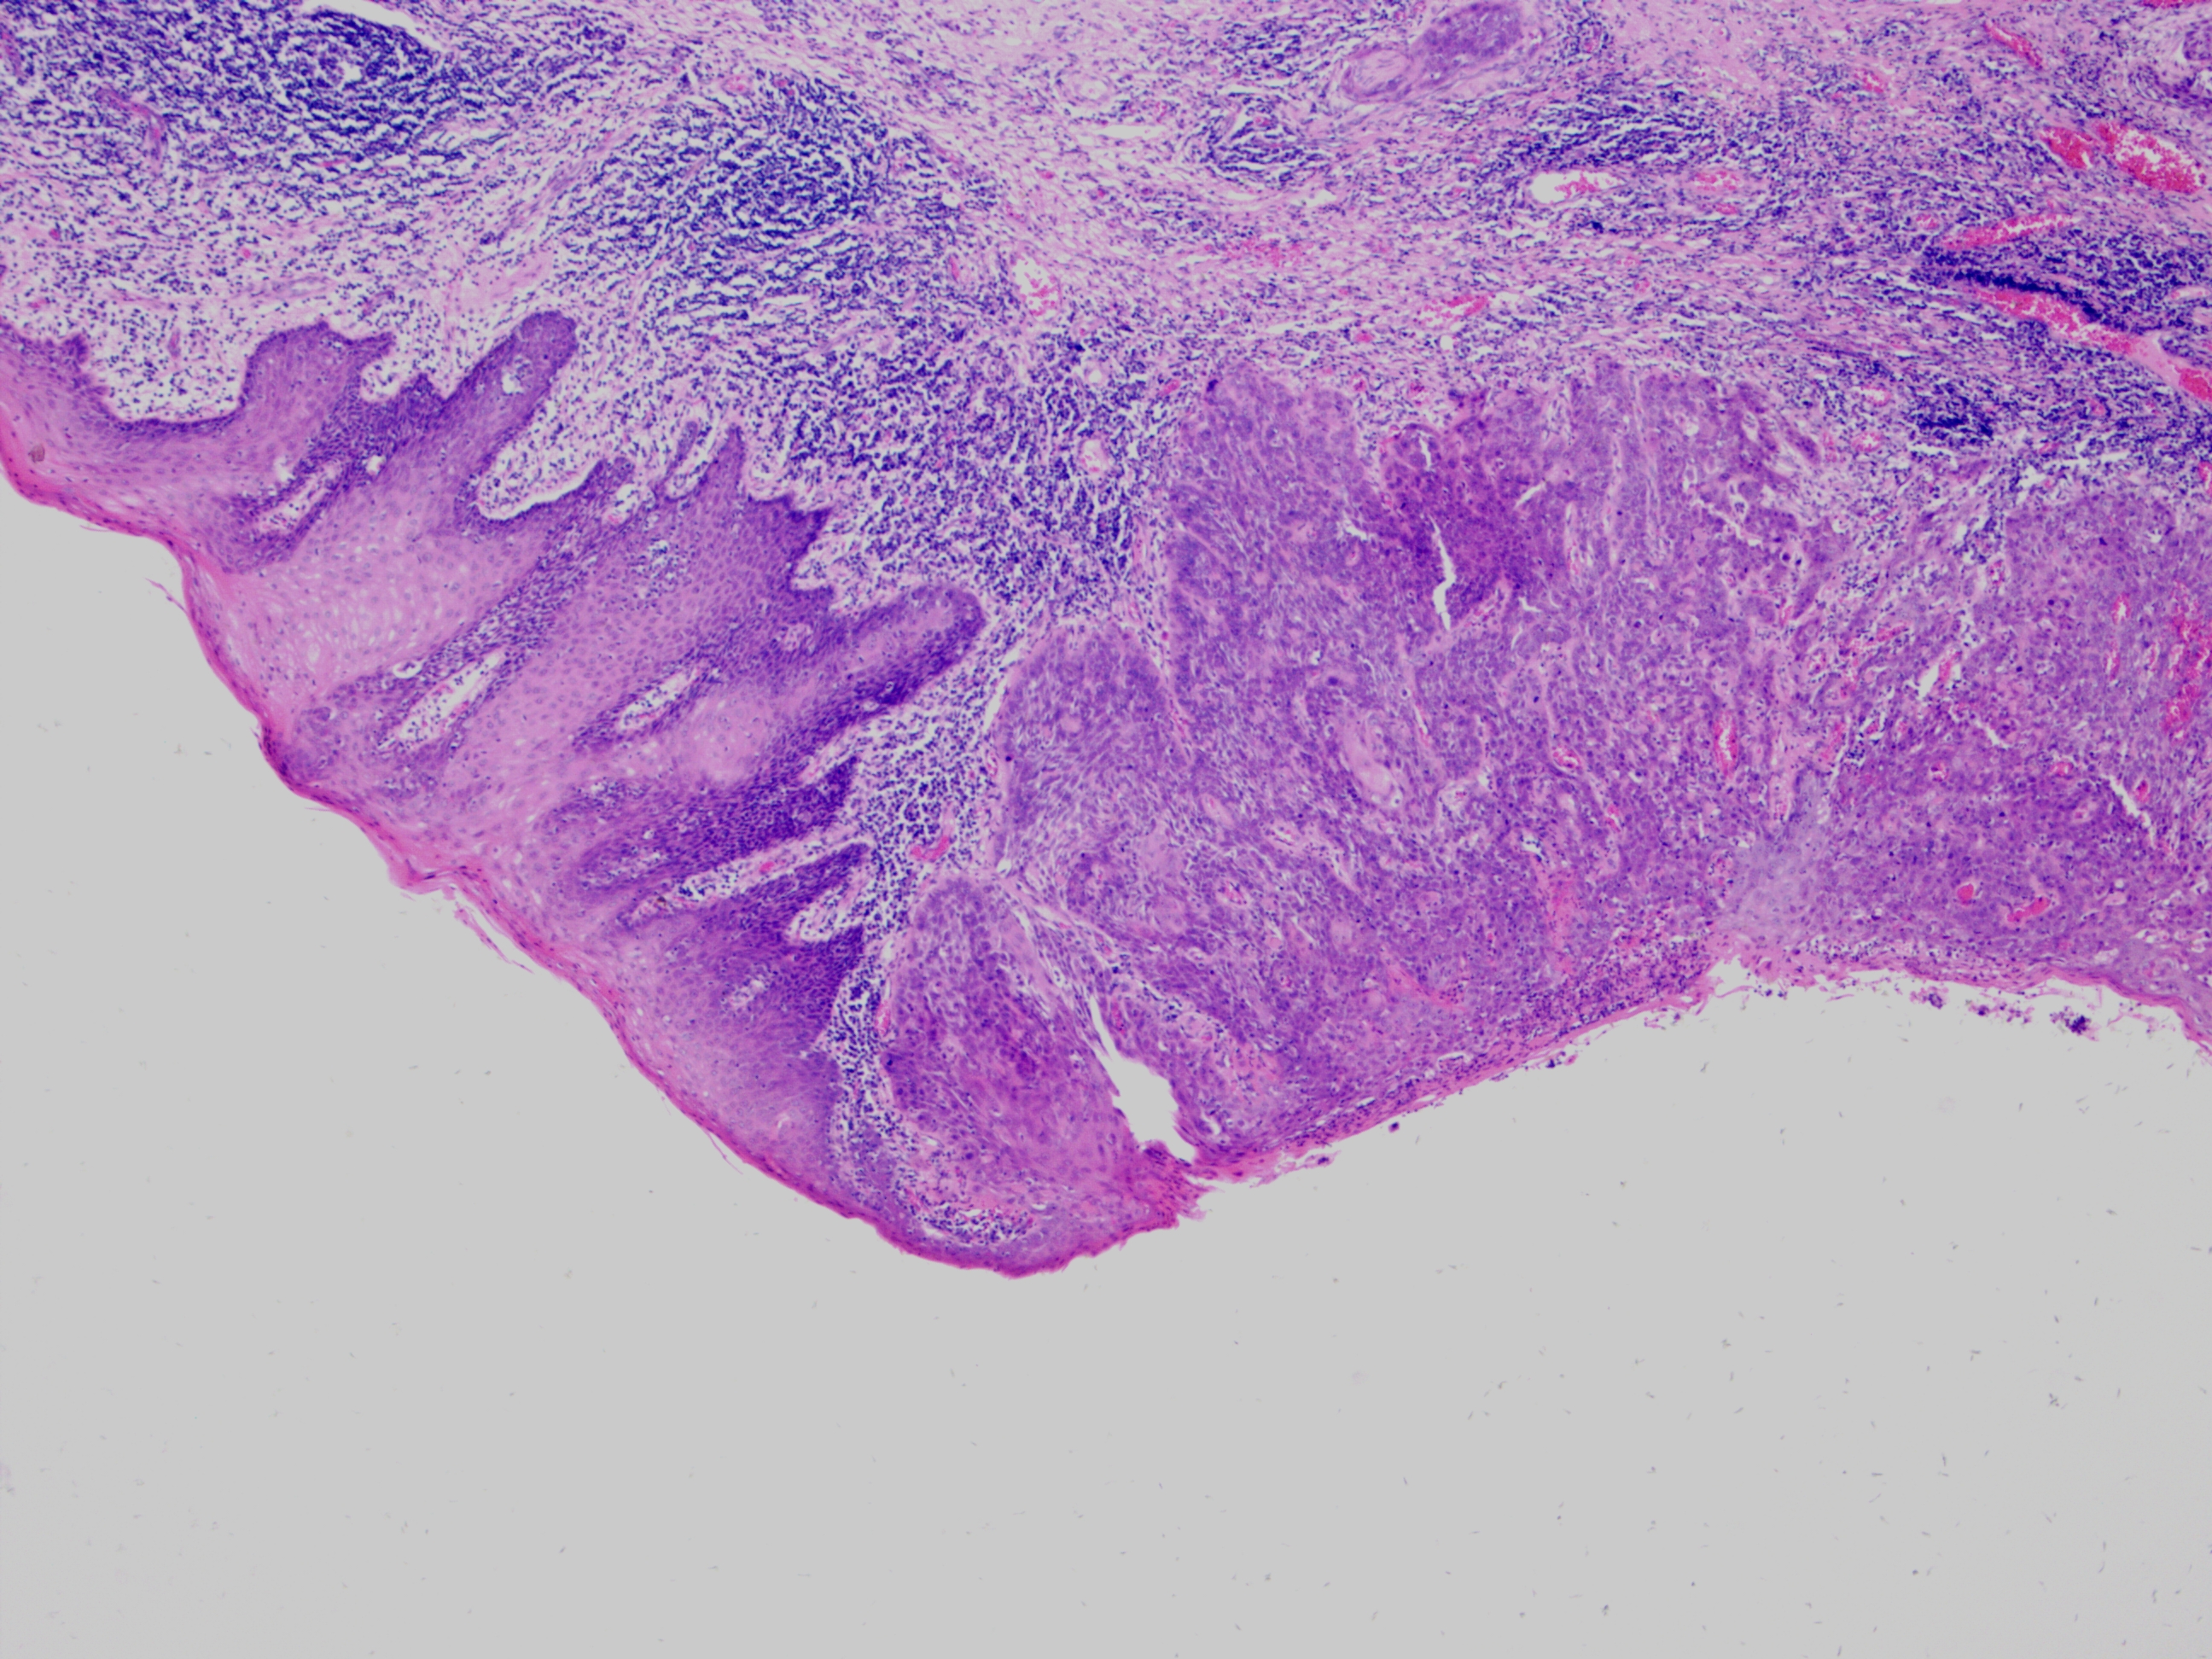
Image 1: H&E stain, 4× objective.
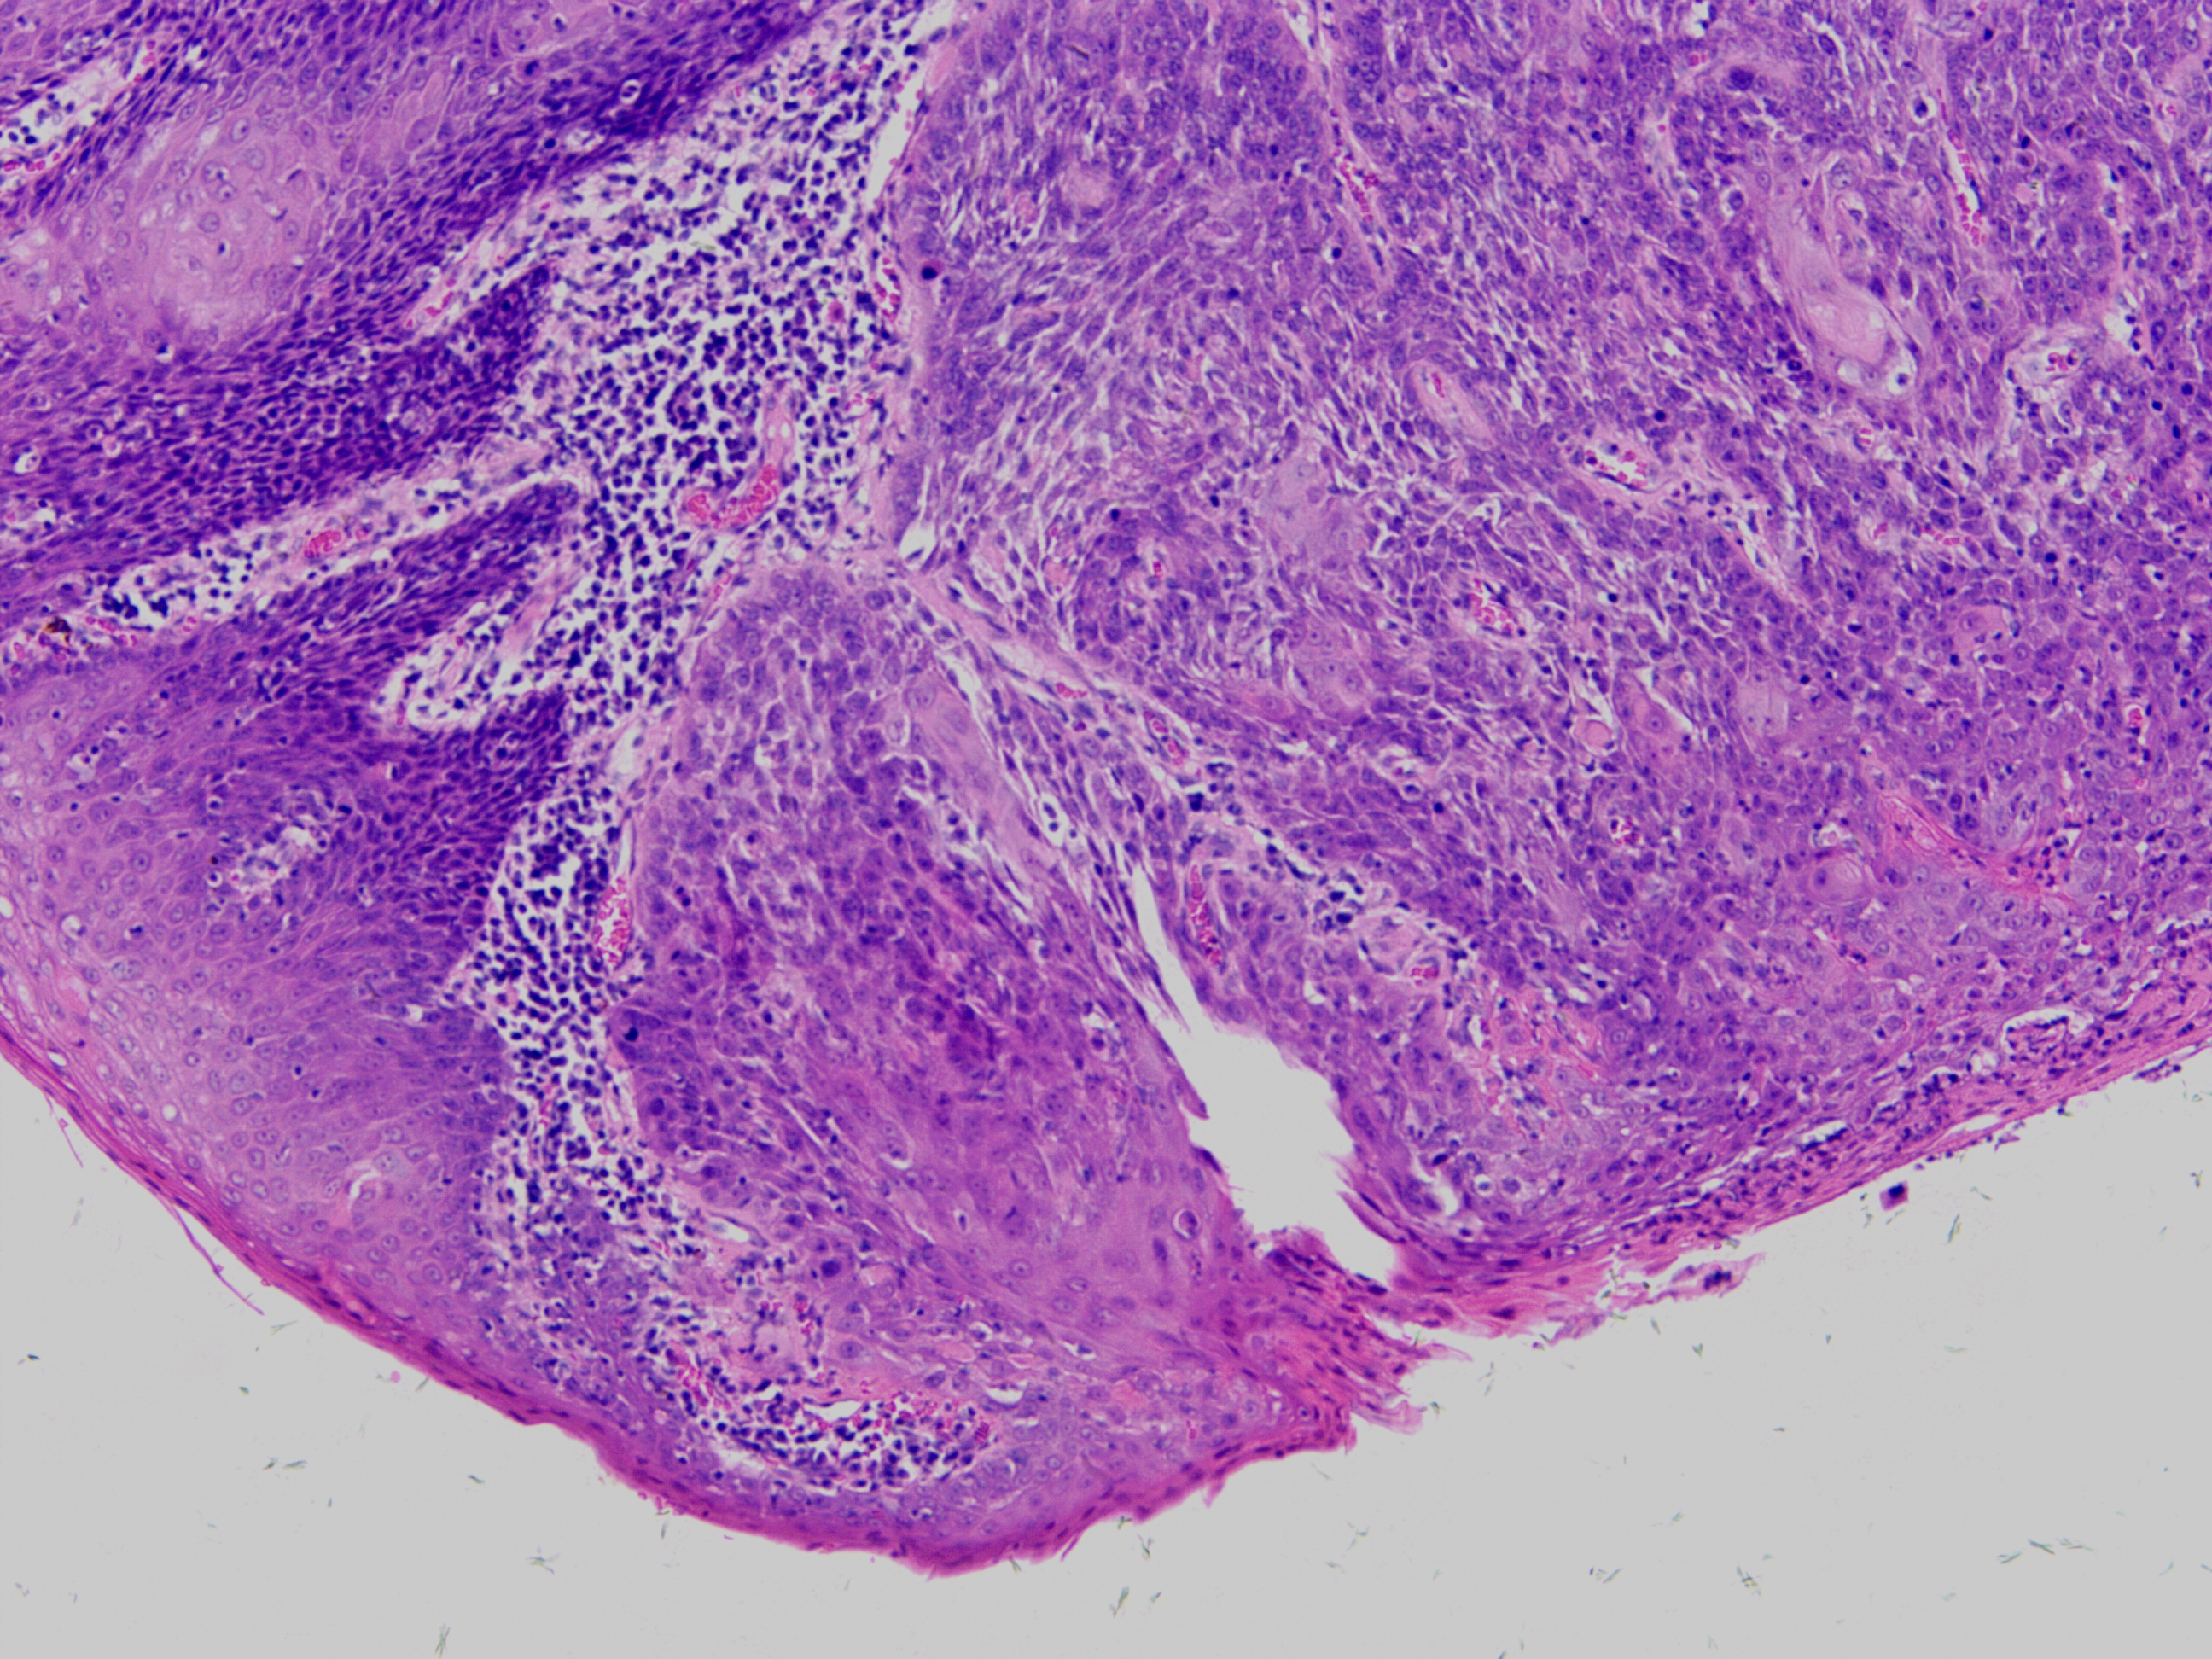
Image 2: H&E stain, 10× objective.
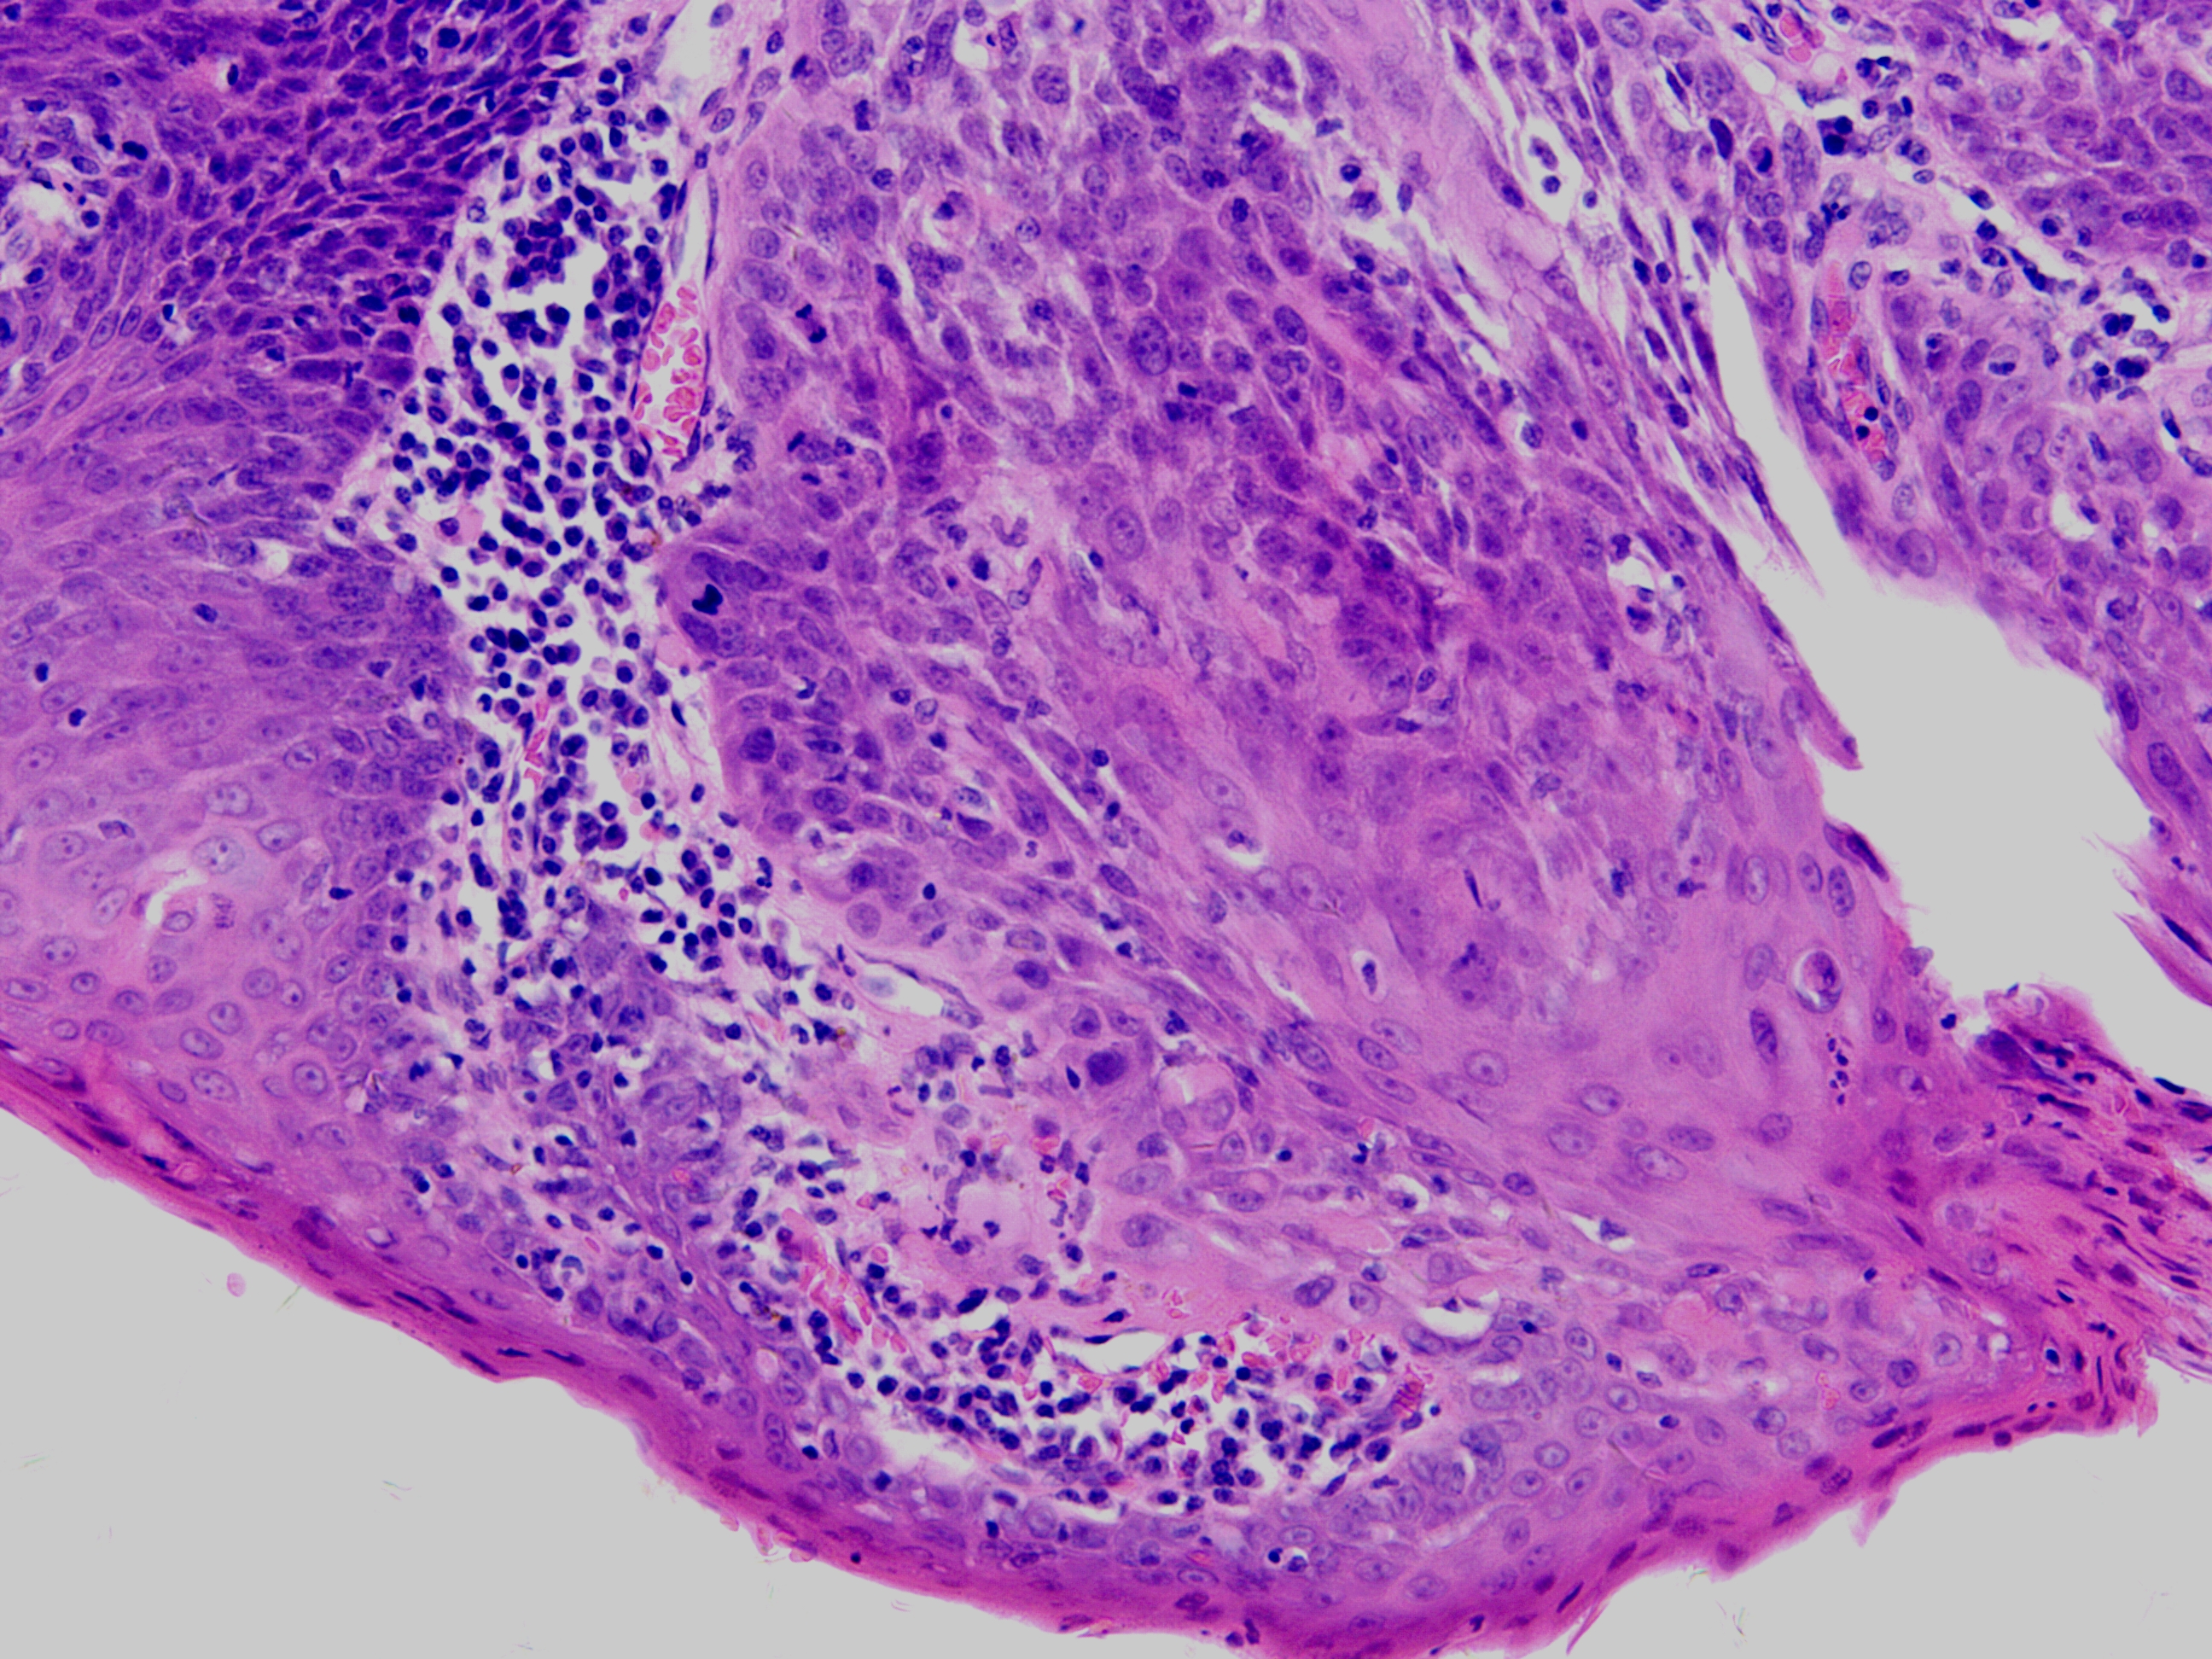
Image 3: H&E stain, 20× objective.
Three microscope photos: a lesion removed from the oropharynx or palate, stained with H&E, showing the lesion.
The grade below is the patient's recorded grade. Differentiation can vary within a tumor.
Diagnosis: squamous cell carcinoma
Histologic grade: well differentiated